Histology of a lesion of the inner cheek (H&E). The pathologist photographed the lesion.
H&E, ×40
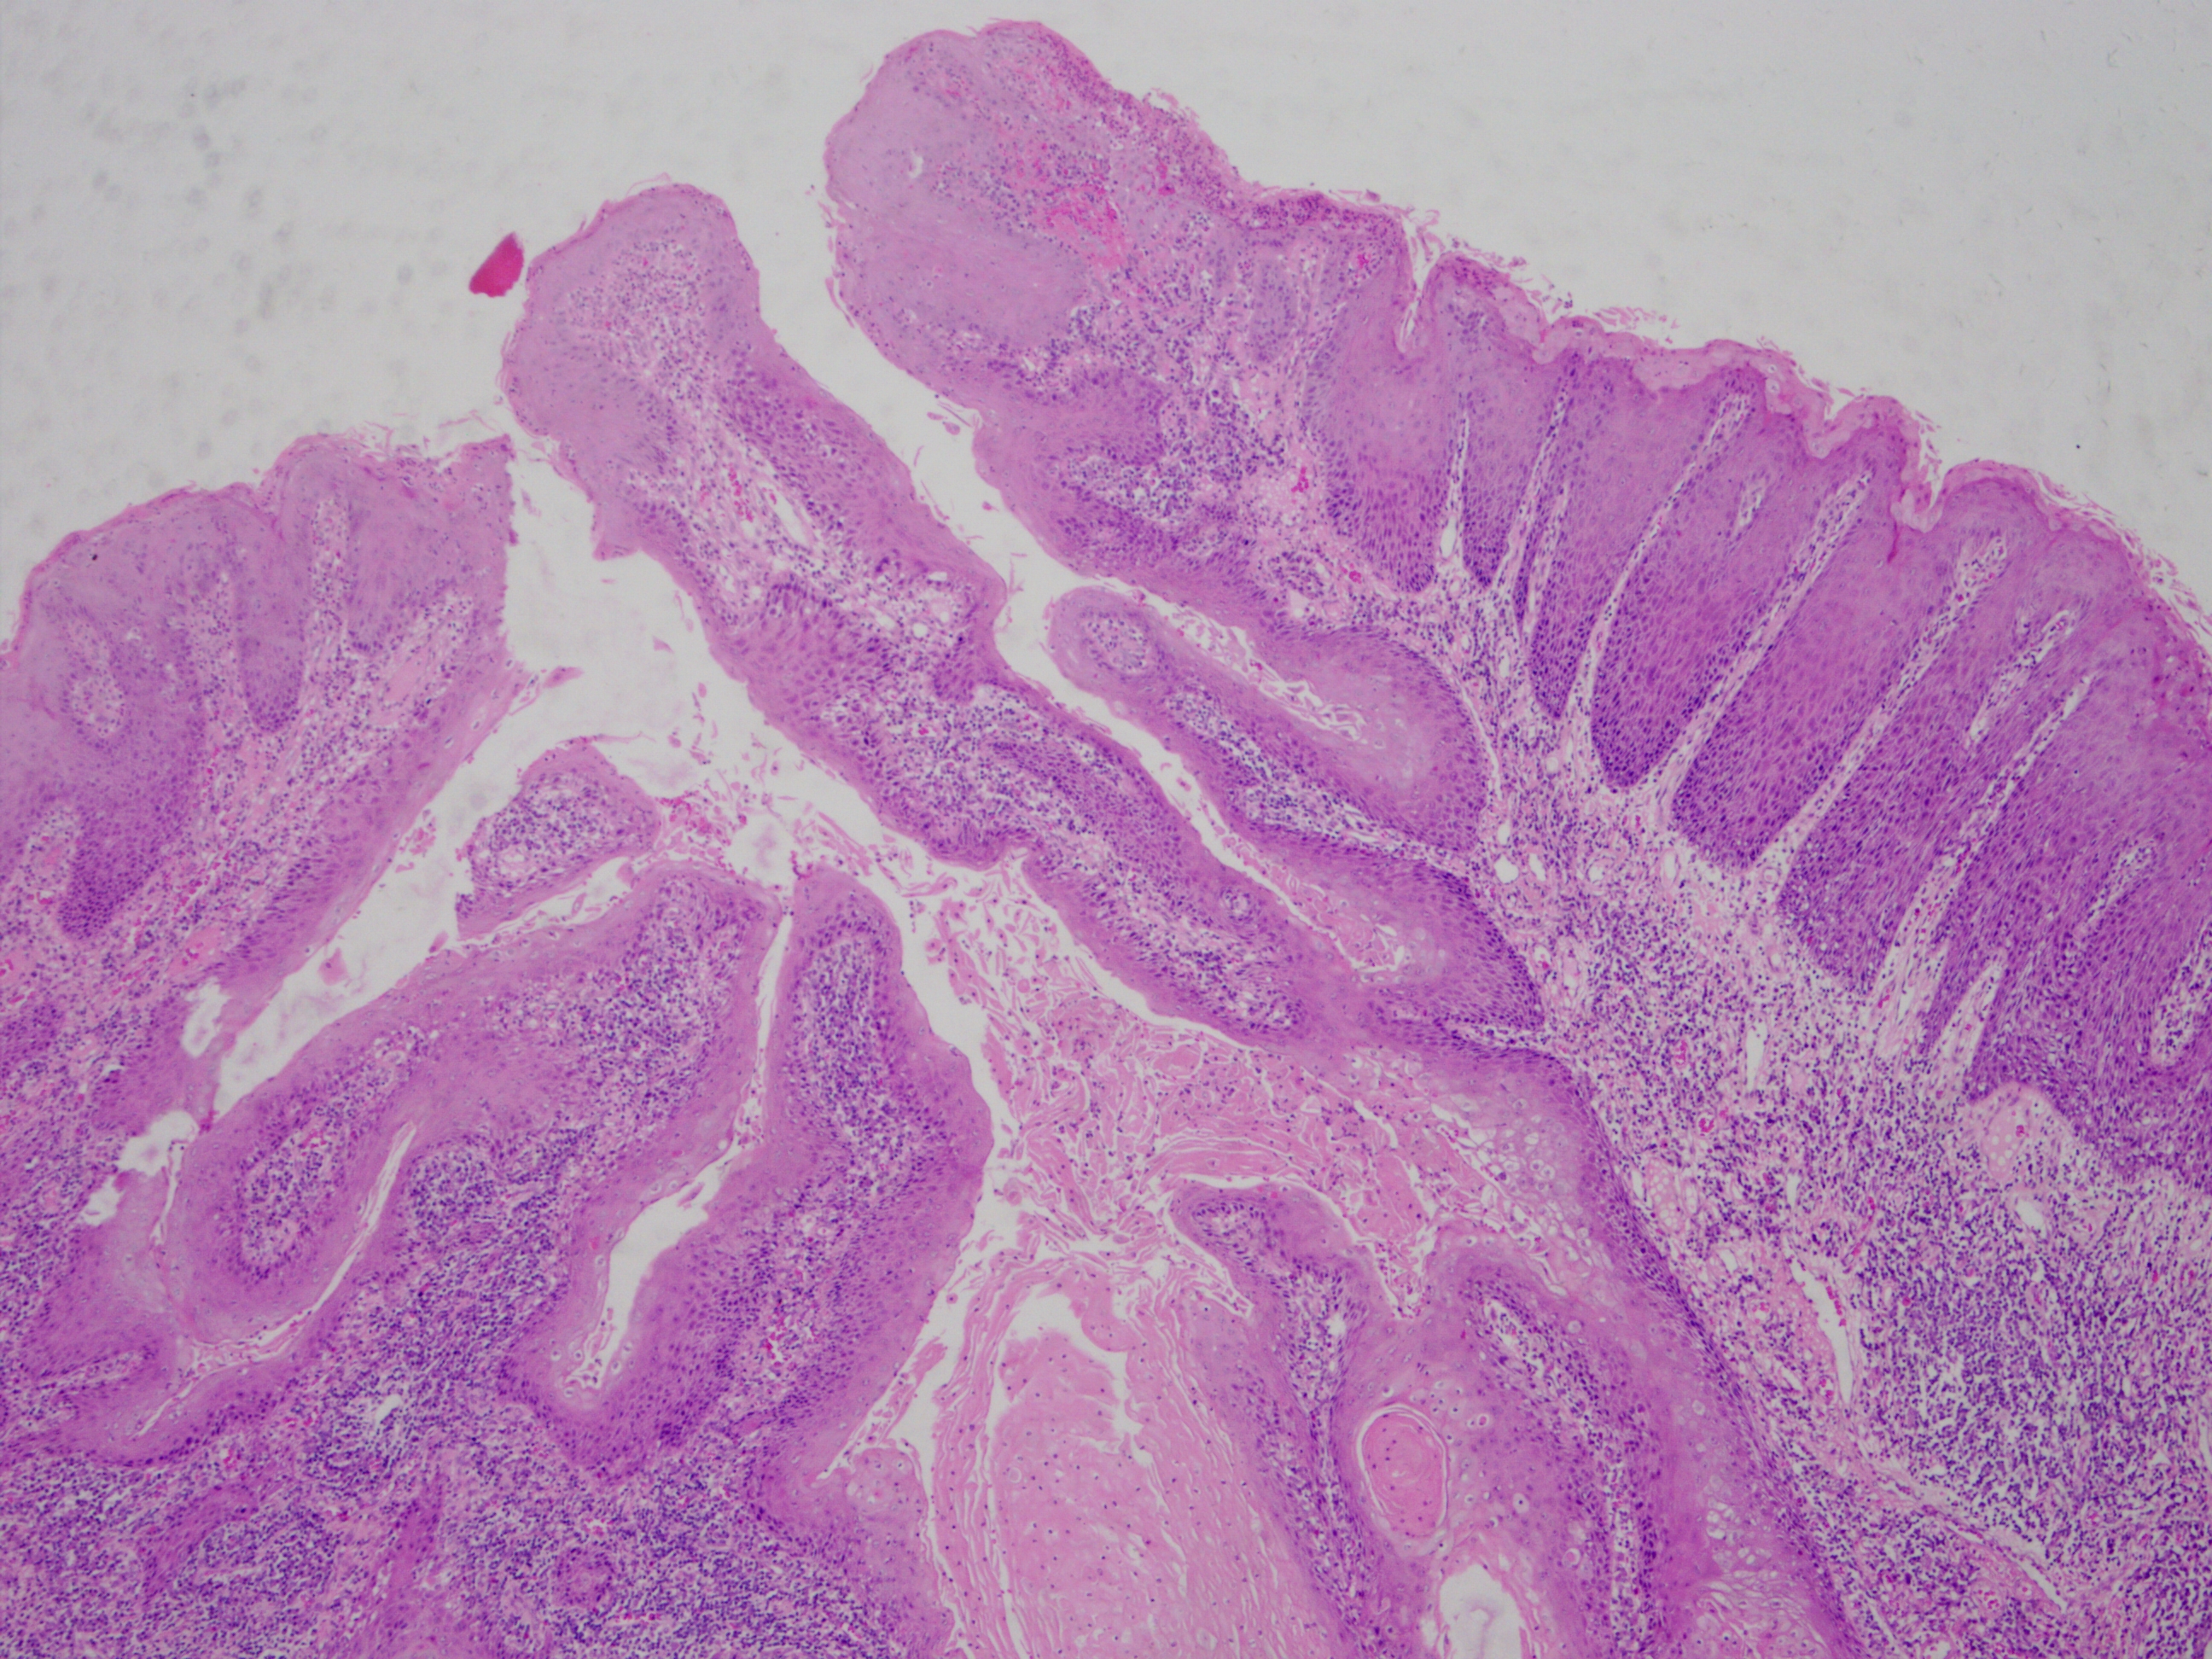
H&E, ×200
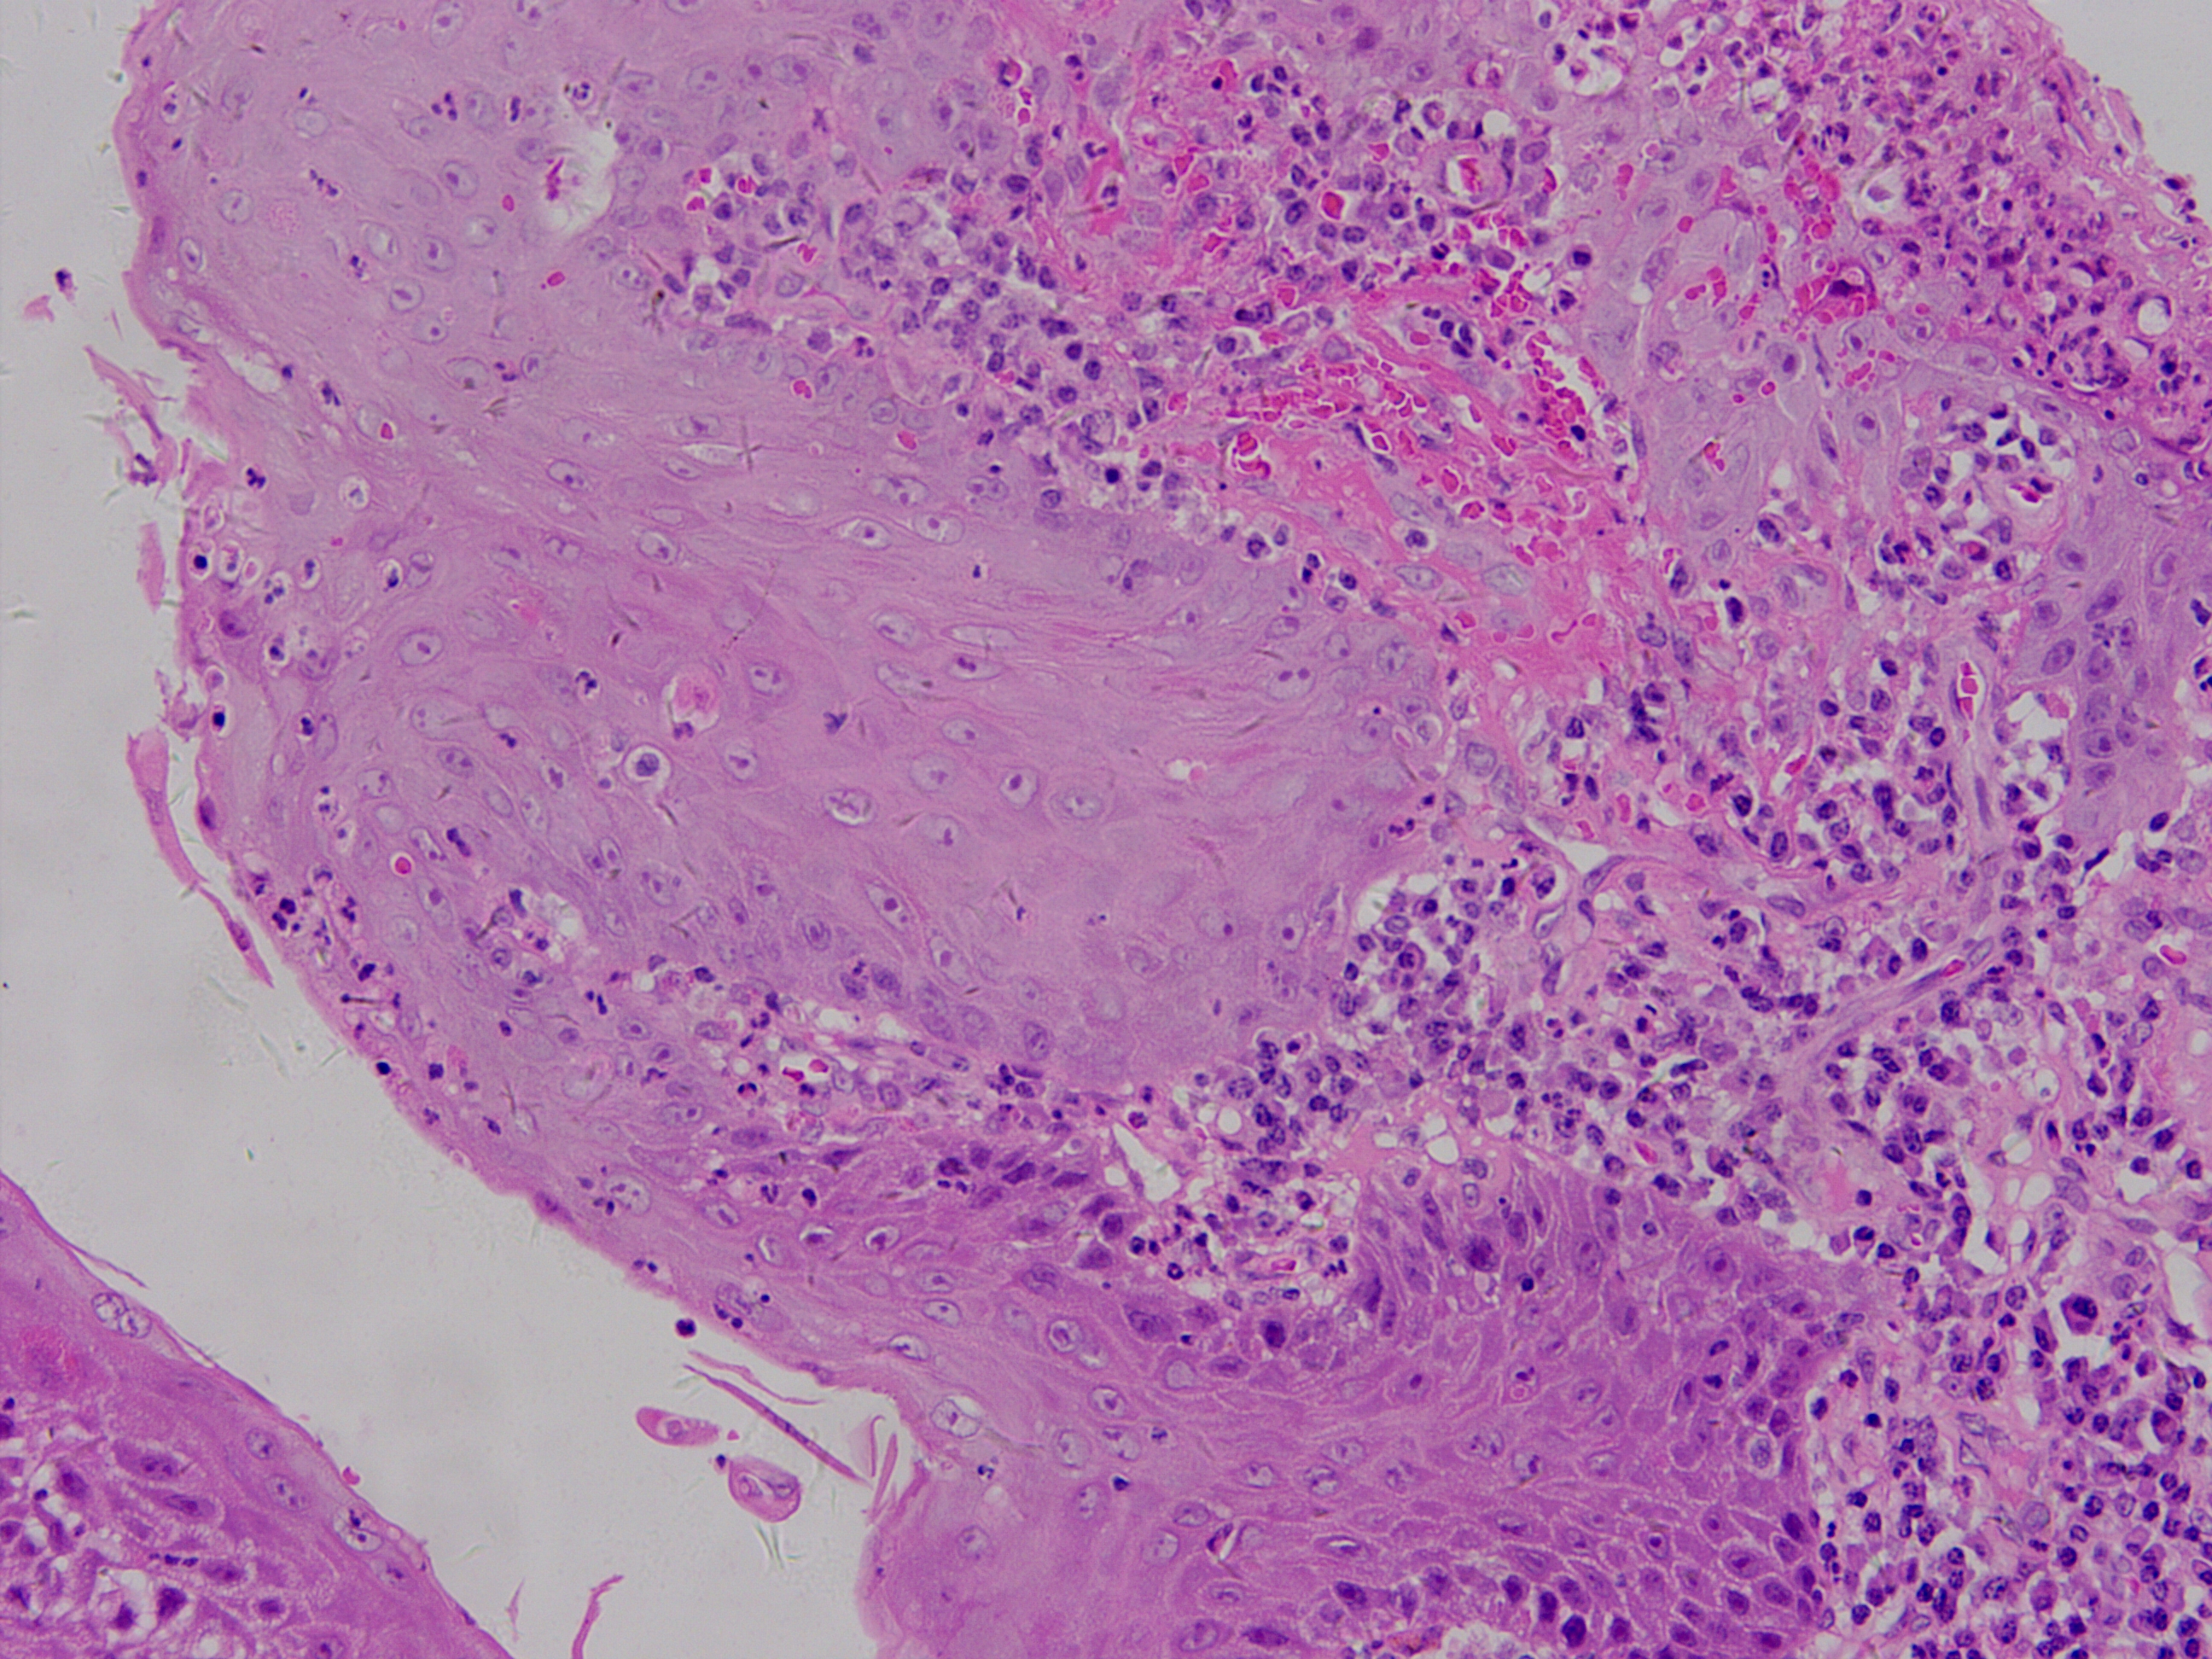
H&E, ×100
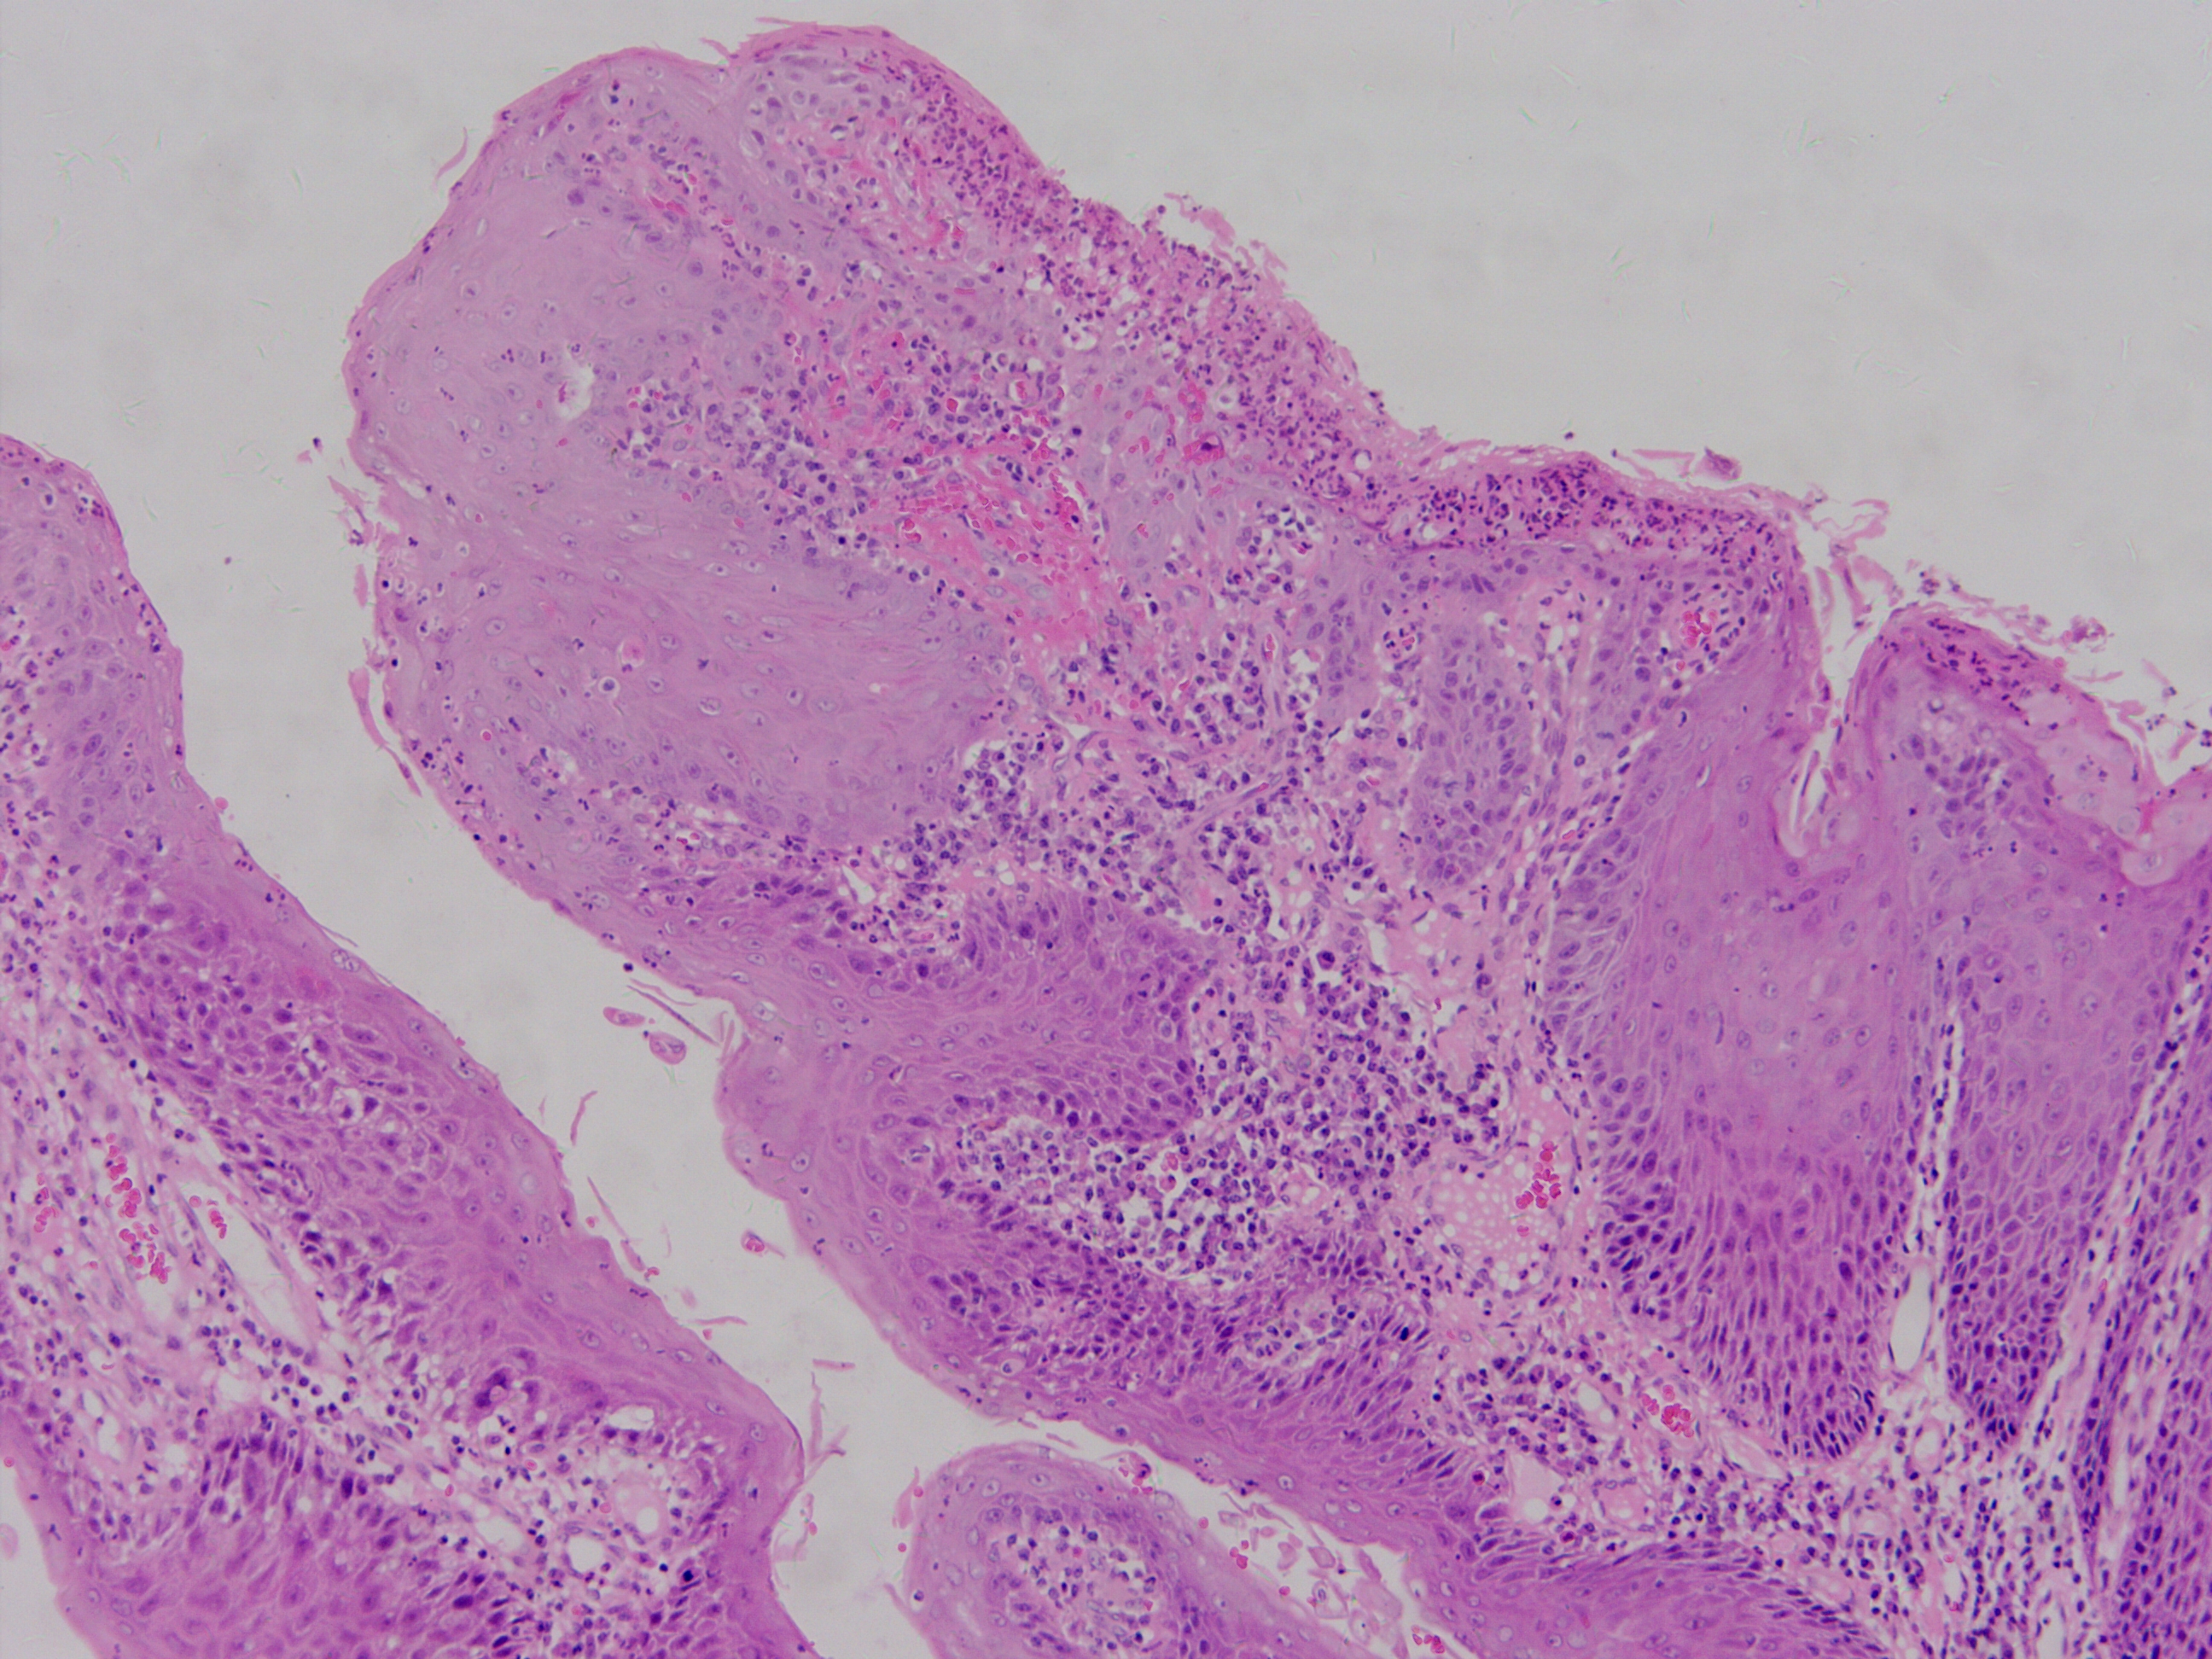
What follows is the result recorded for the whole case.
The tumor was diagnosed as well differentiated oral squamous cell carcinoma.